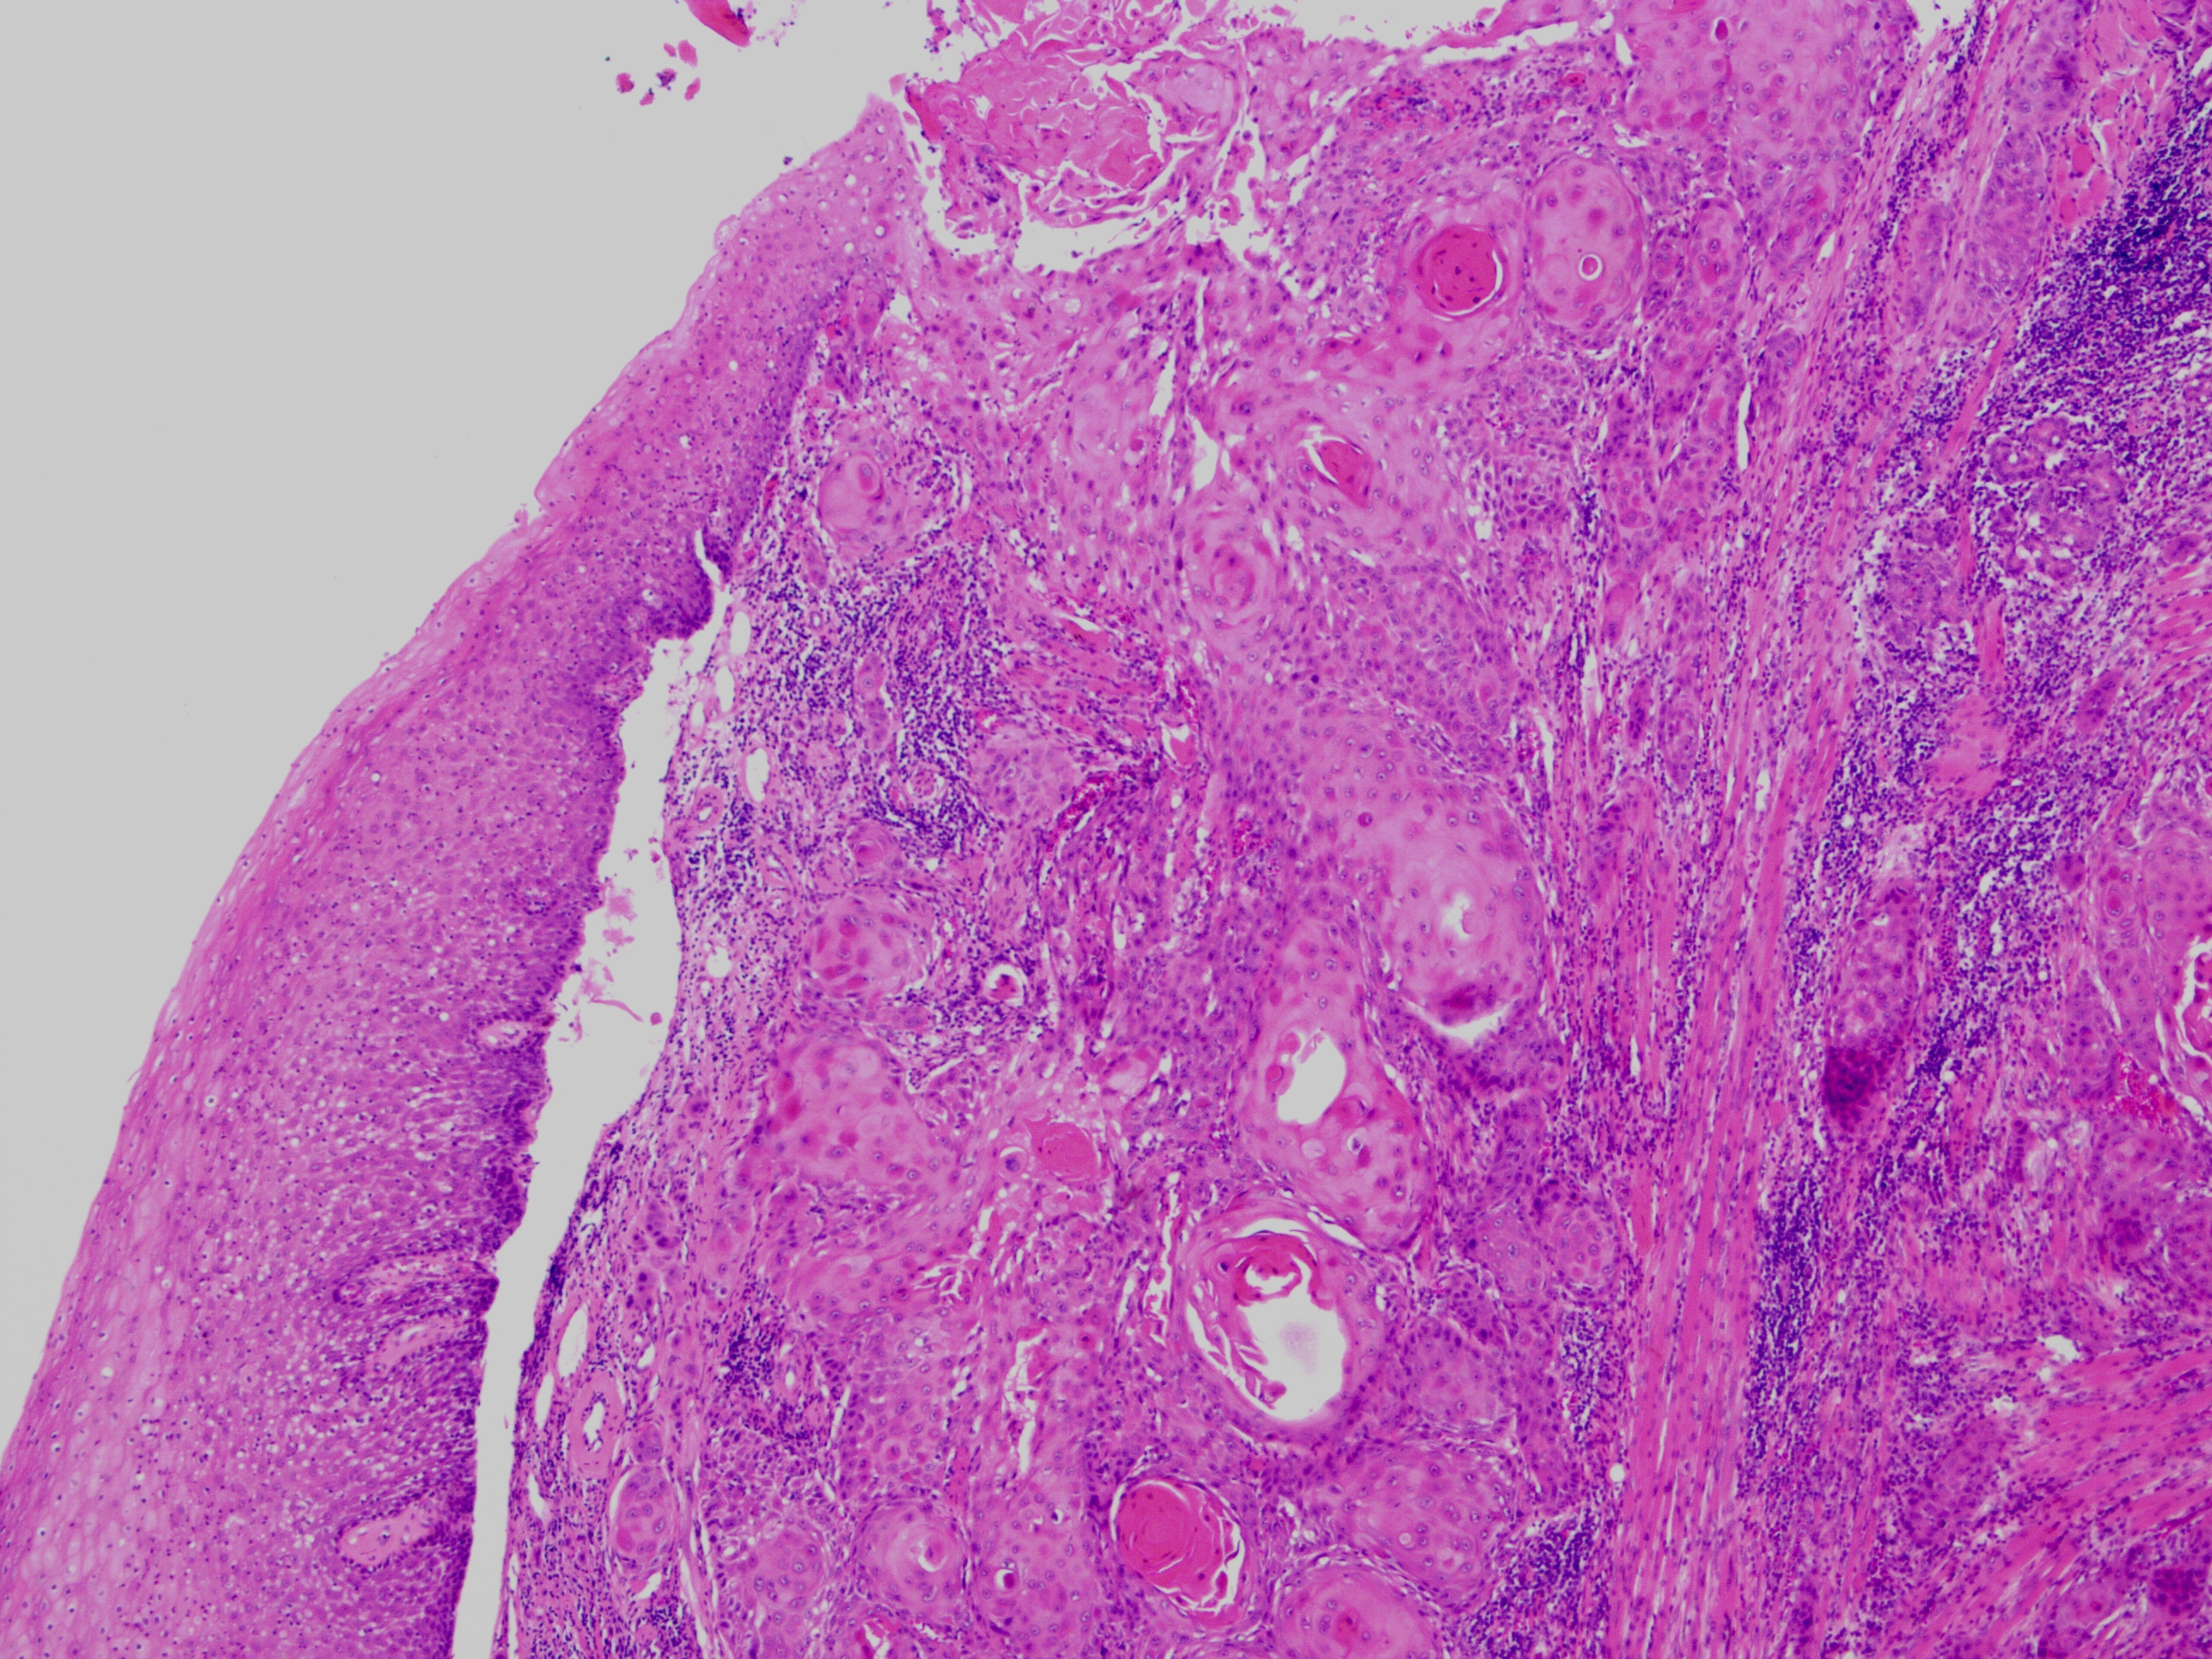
Figure 1. H&E, original magnification x40.
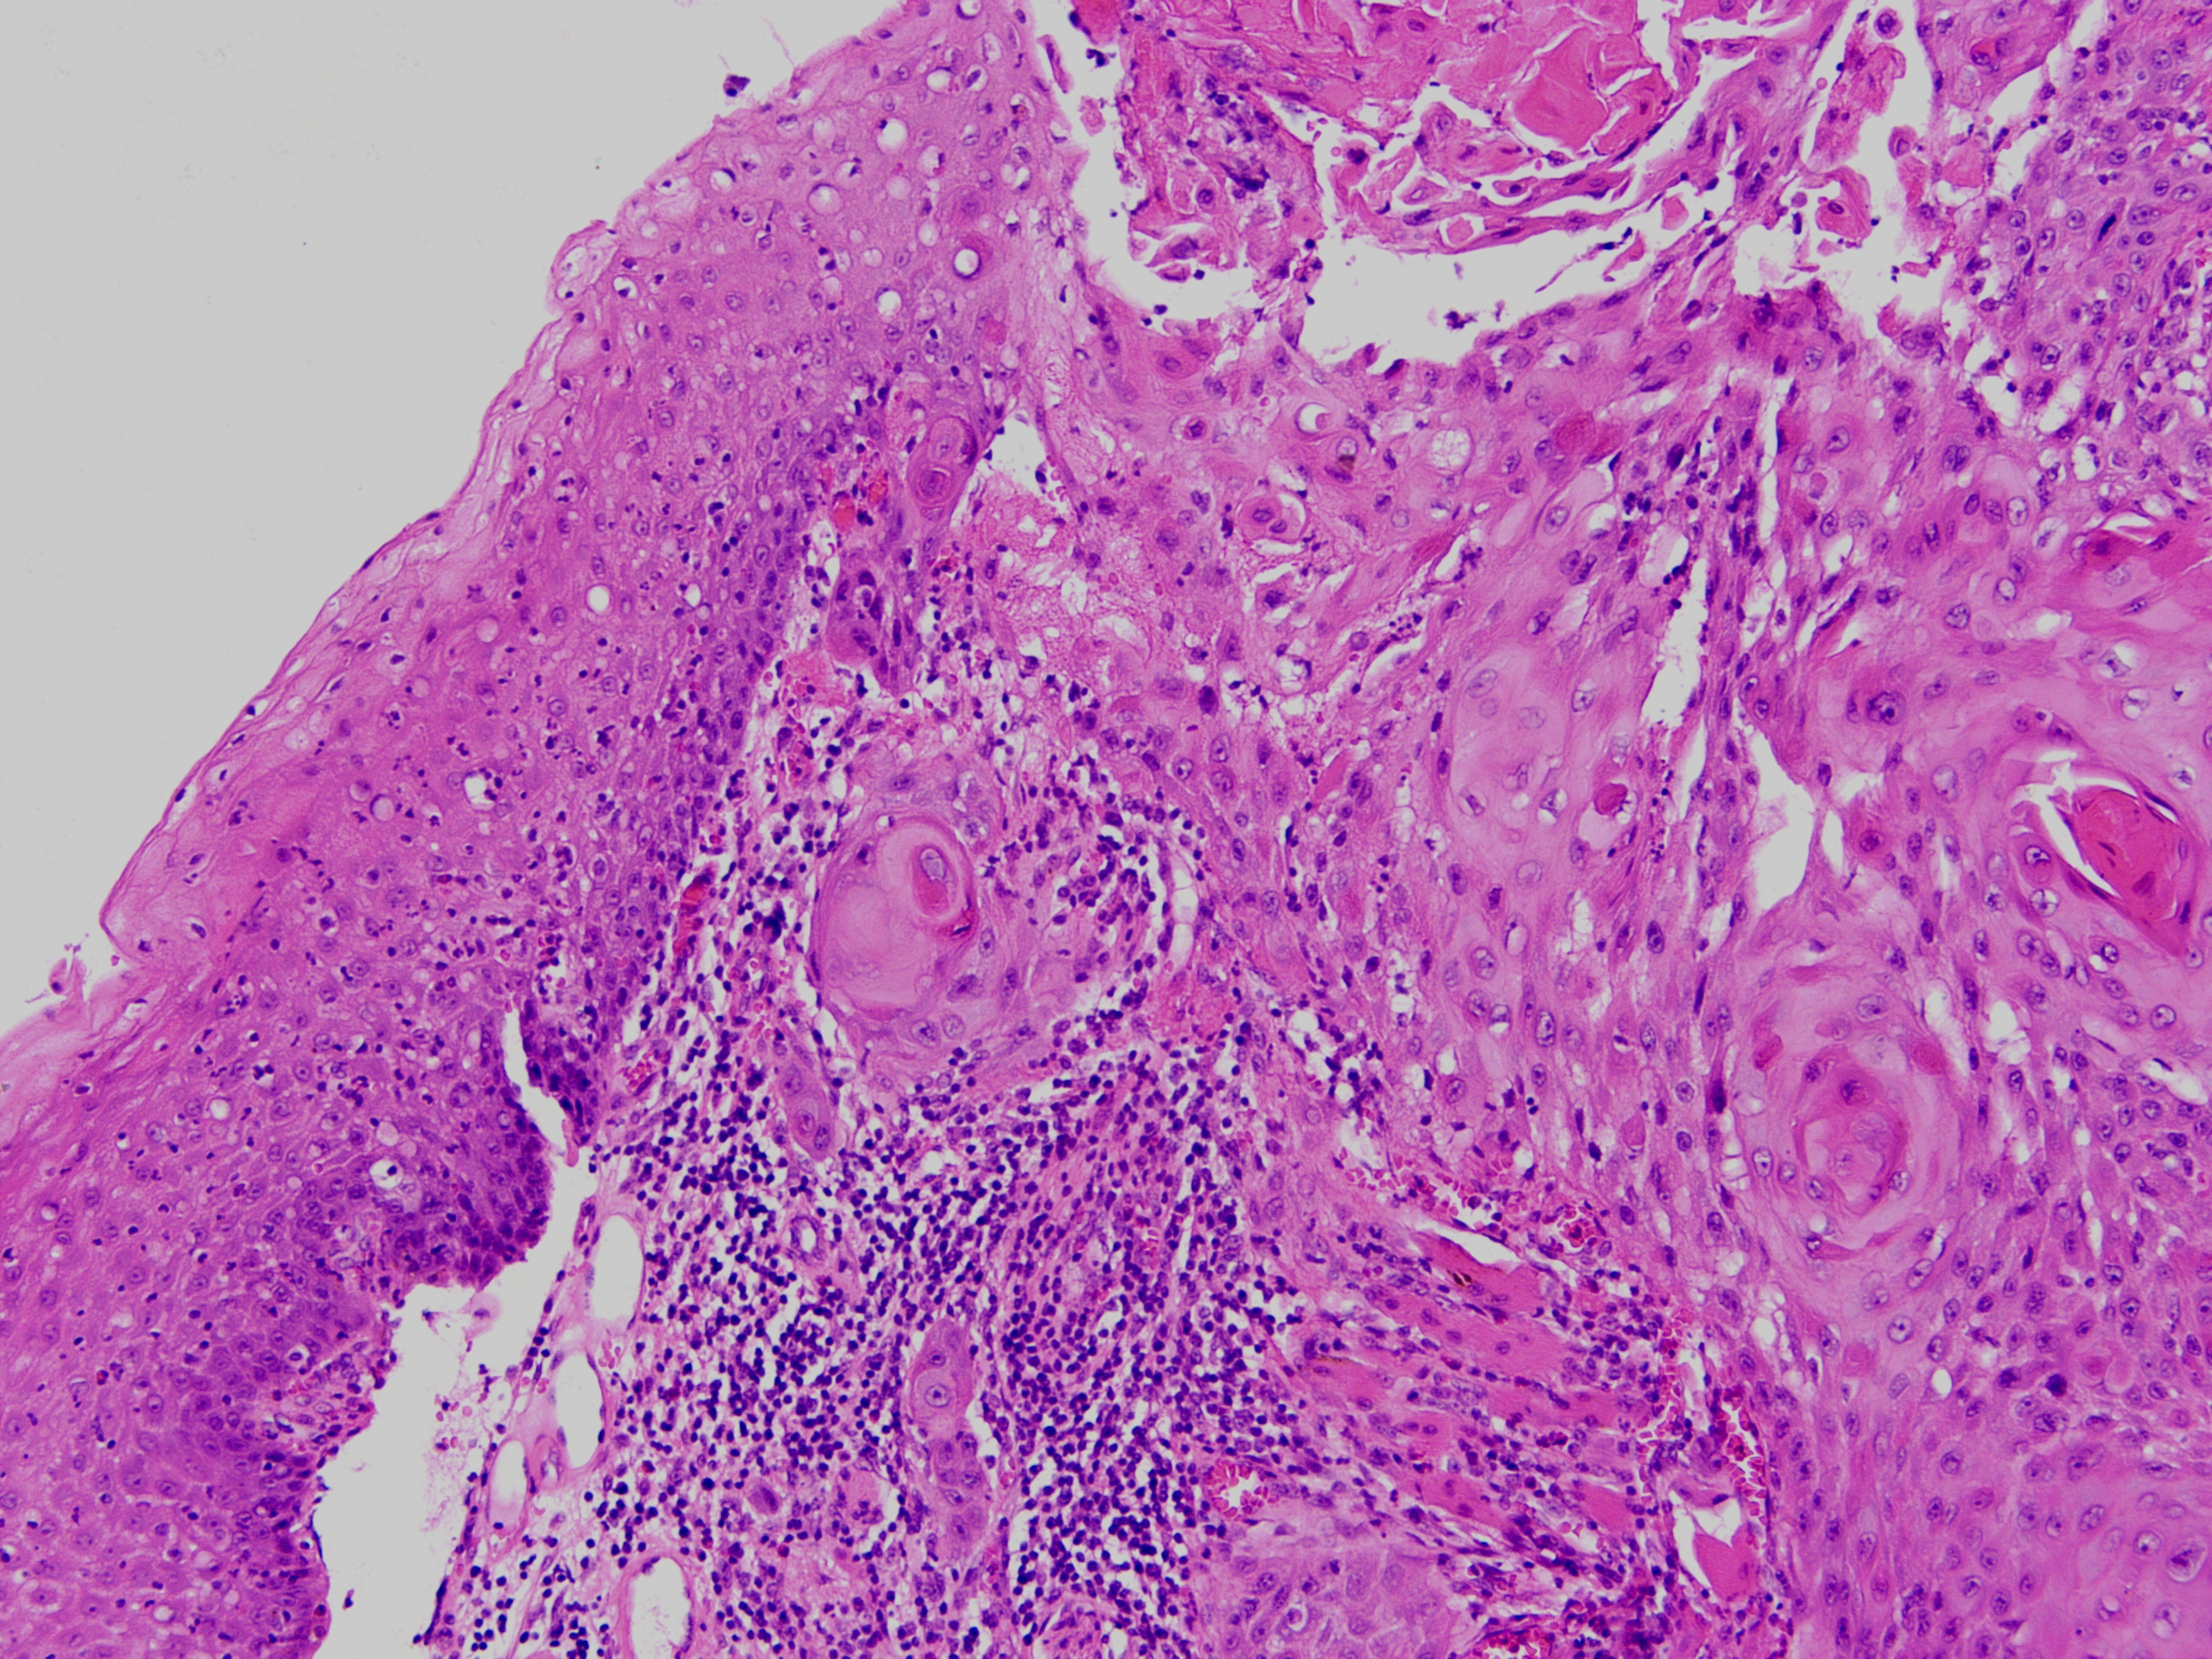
Figure 2. H&E, original magnification x100.
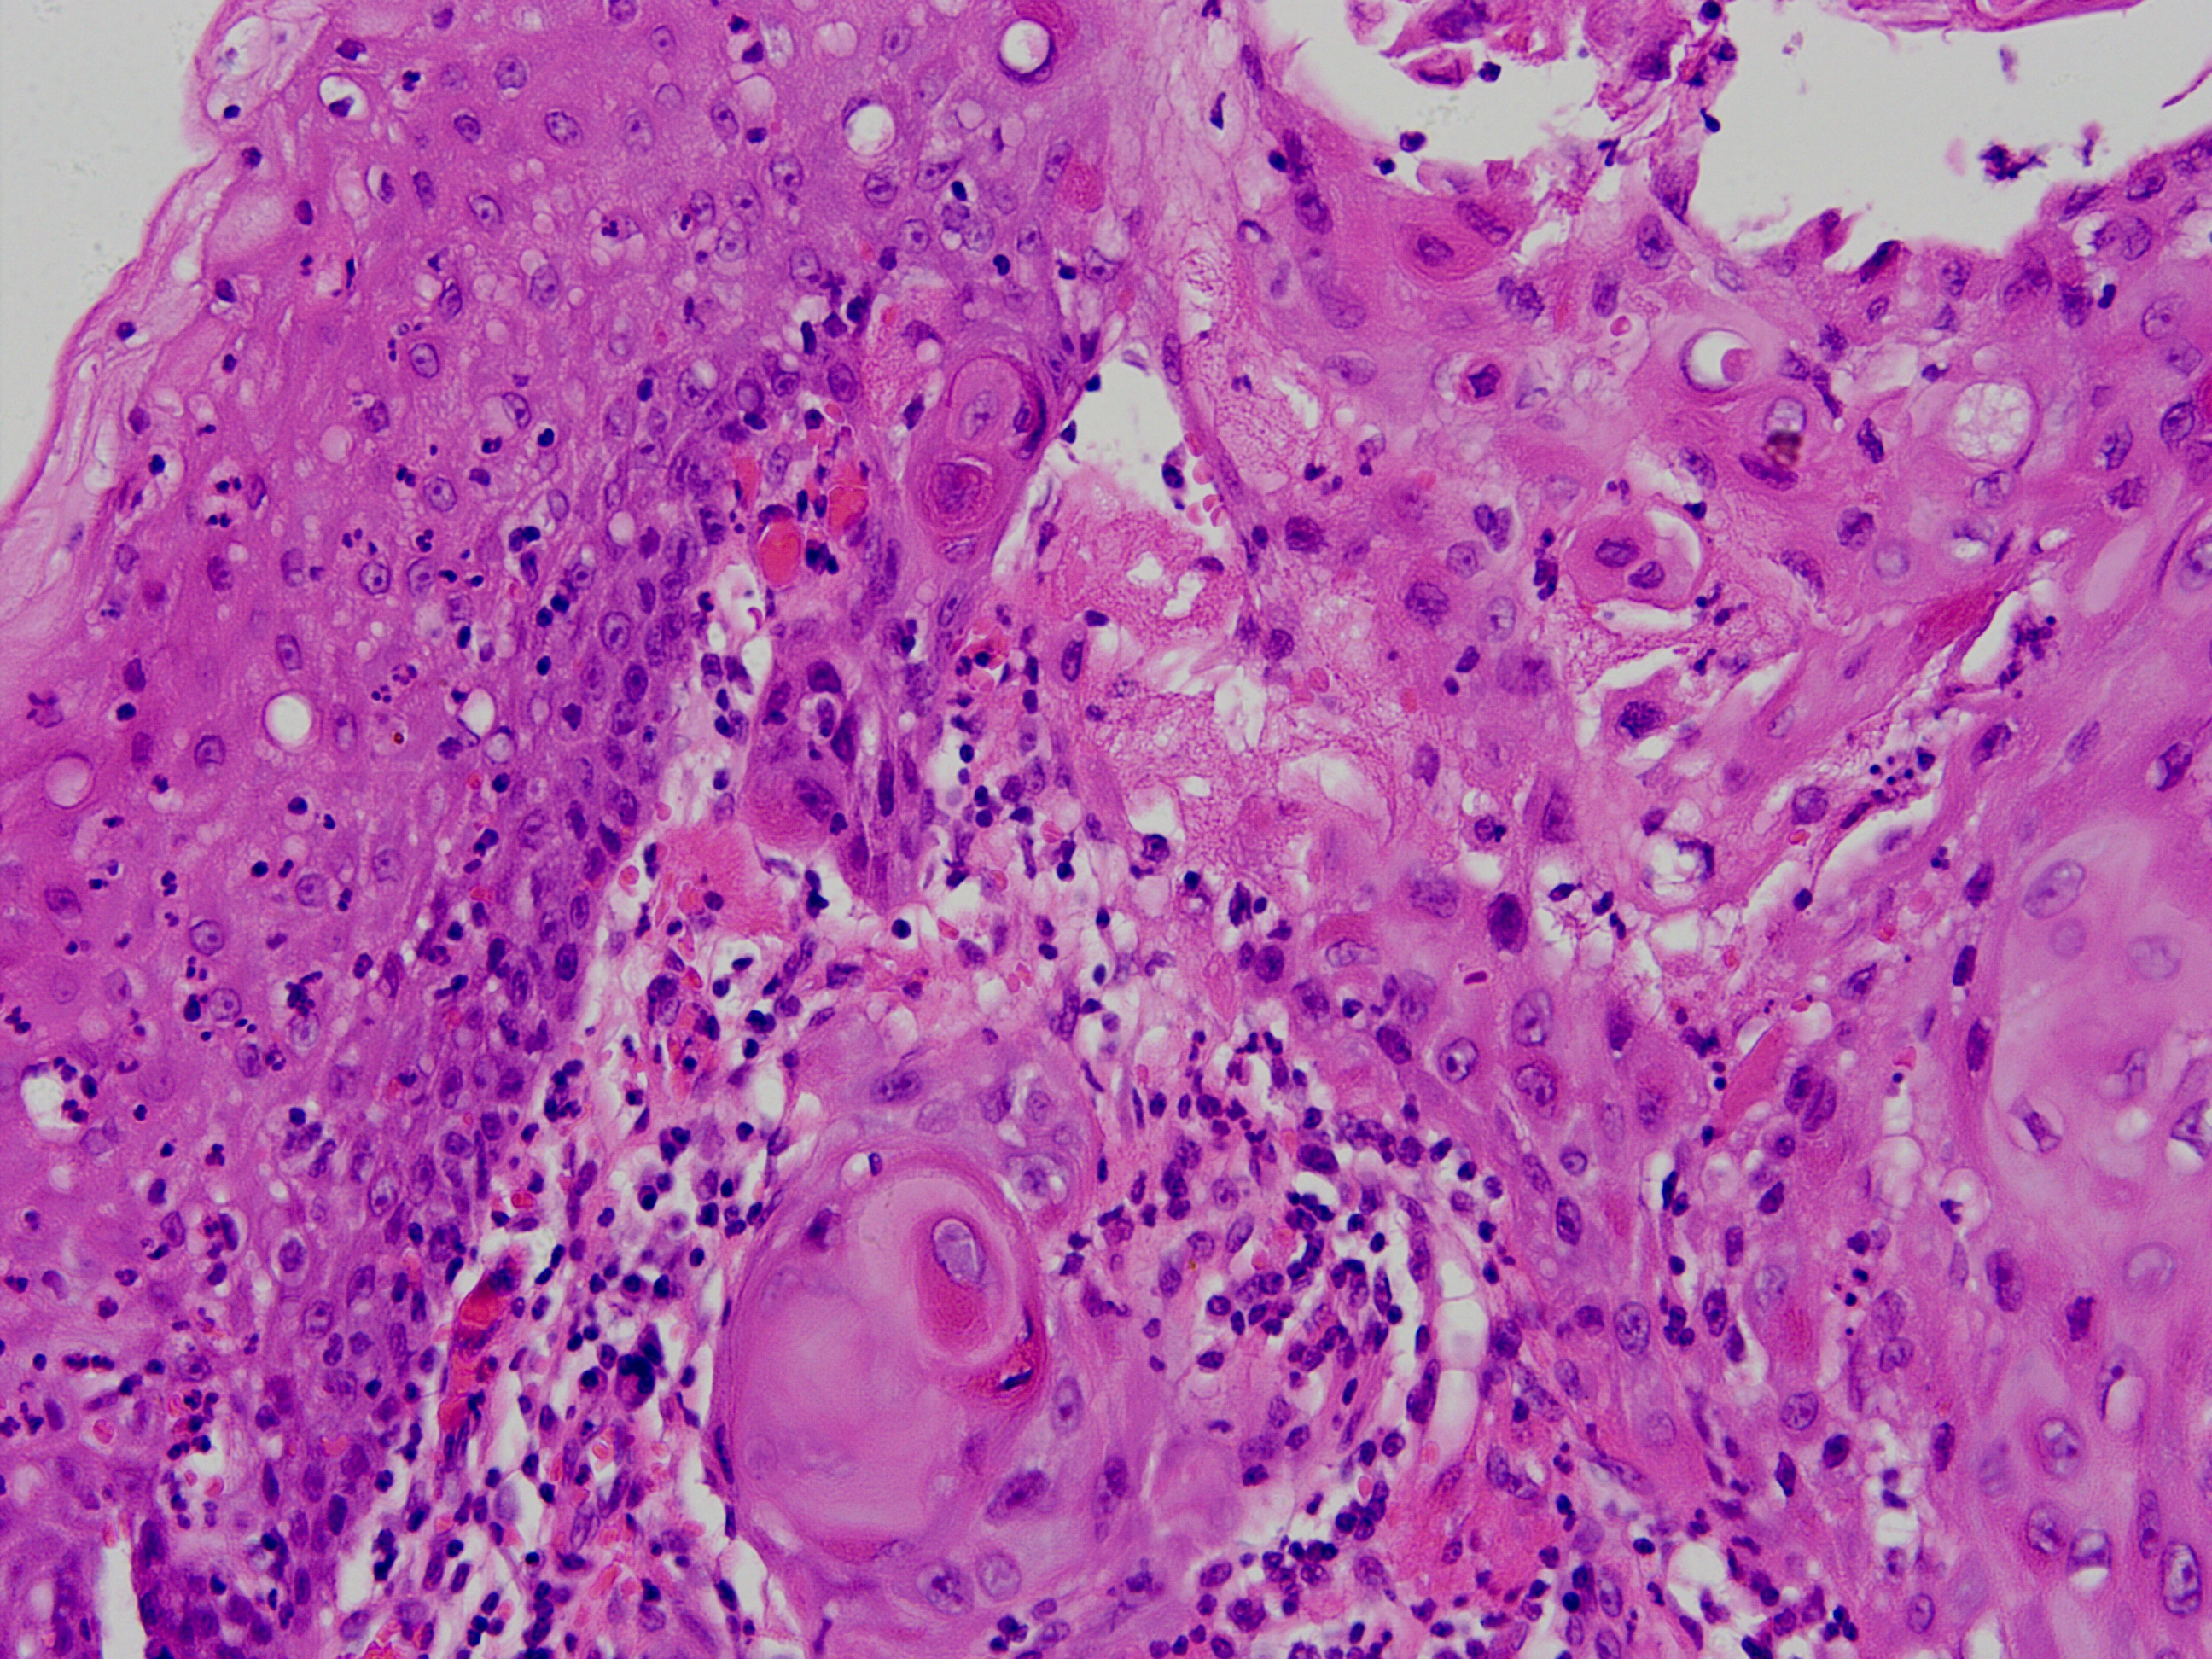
Figure 3. H&E, original magnification x200.
H&E section from the tongue showing the tumor.
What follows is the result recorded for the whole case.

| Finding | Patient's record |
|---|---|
| Diagnosis | squamous cell carcinoma |
| Histologic grade | moderately differentiated |